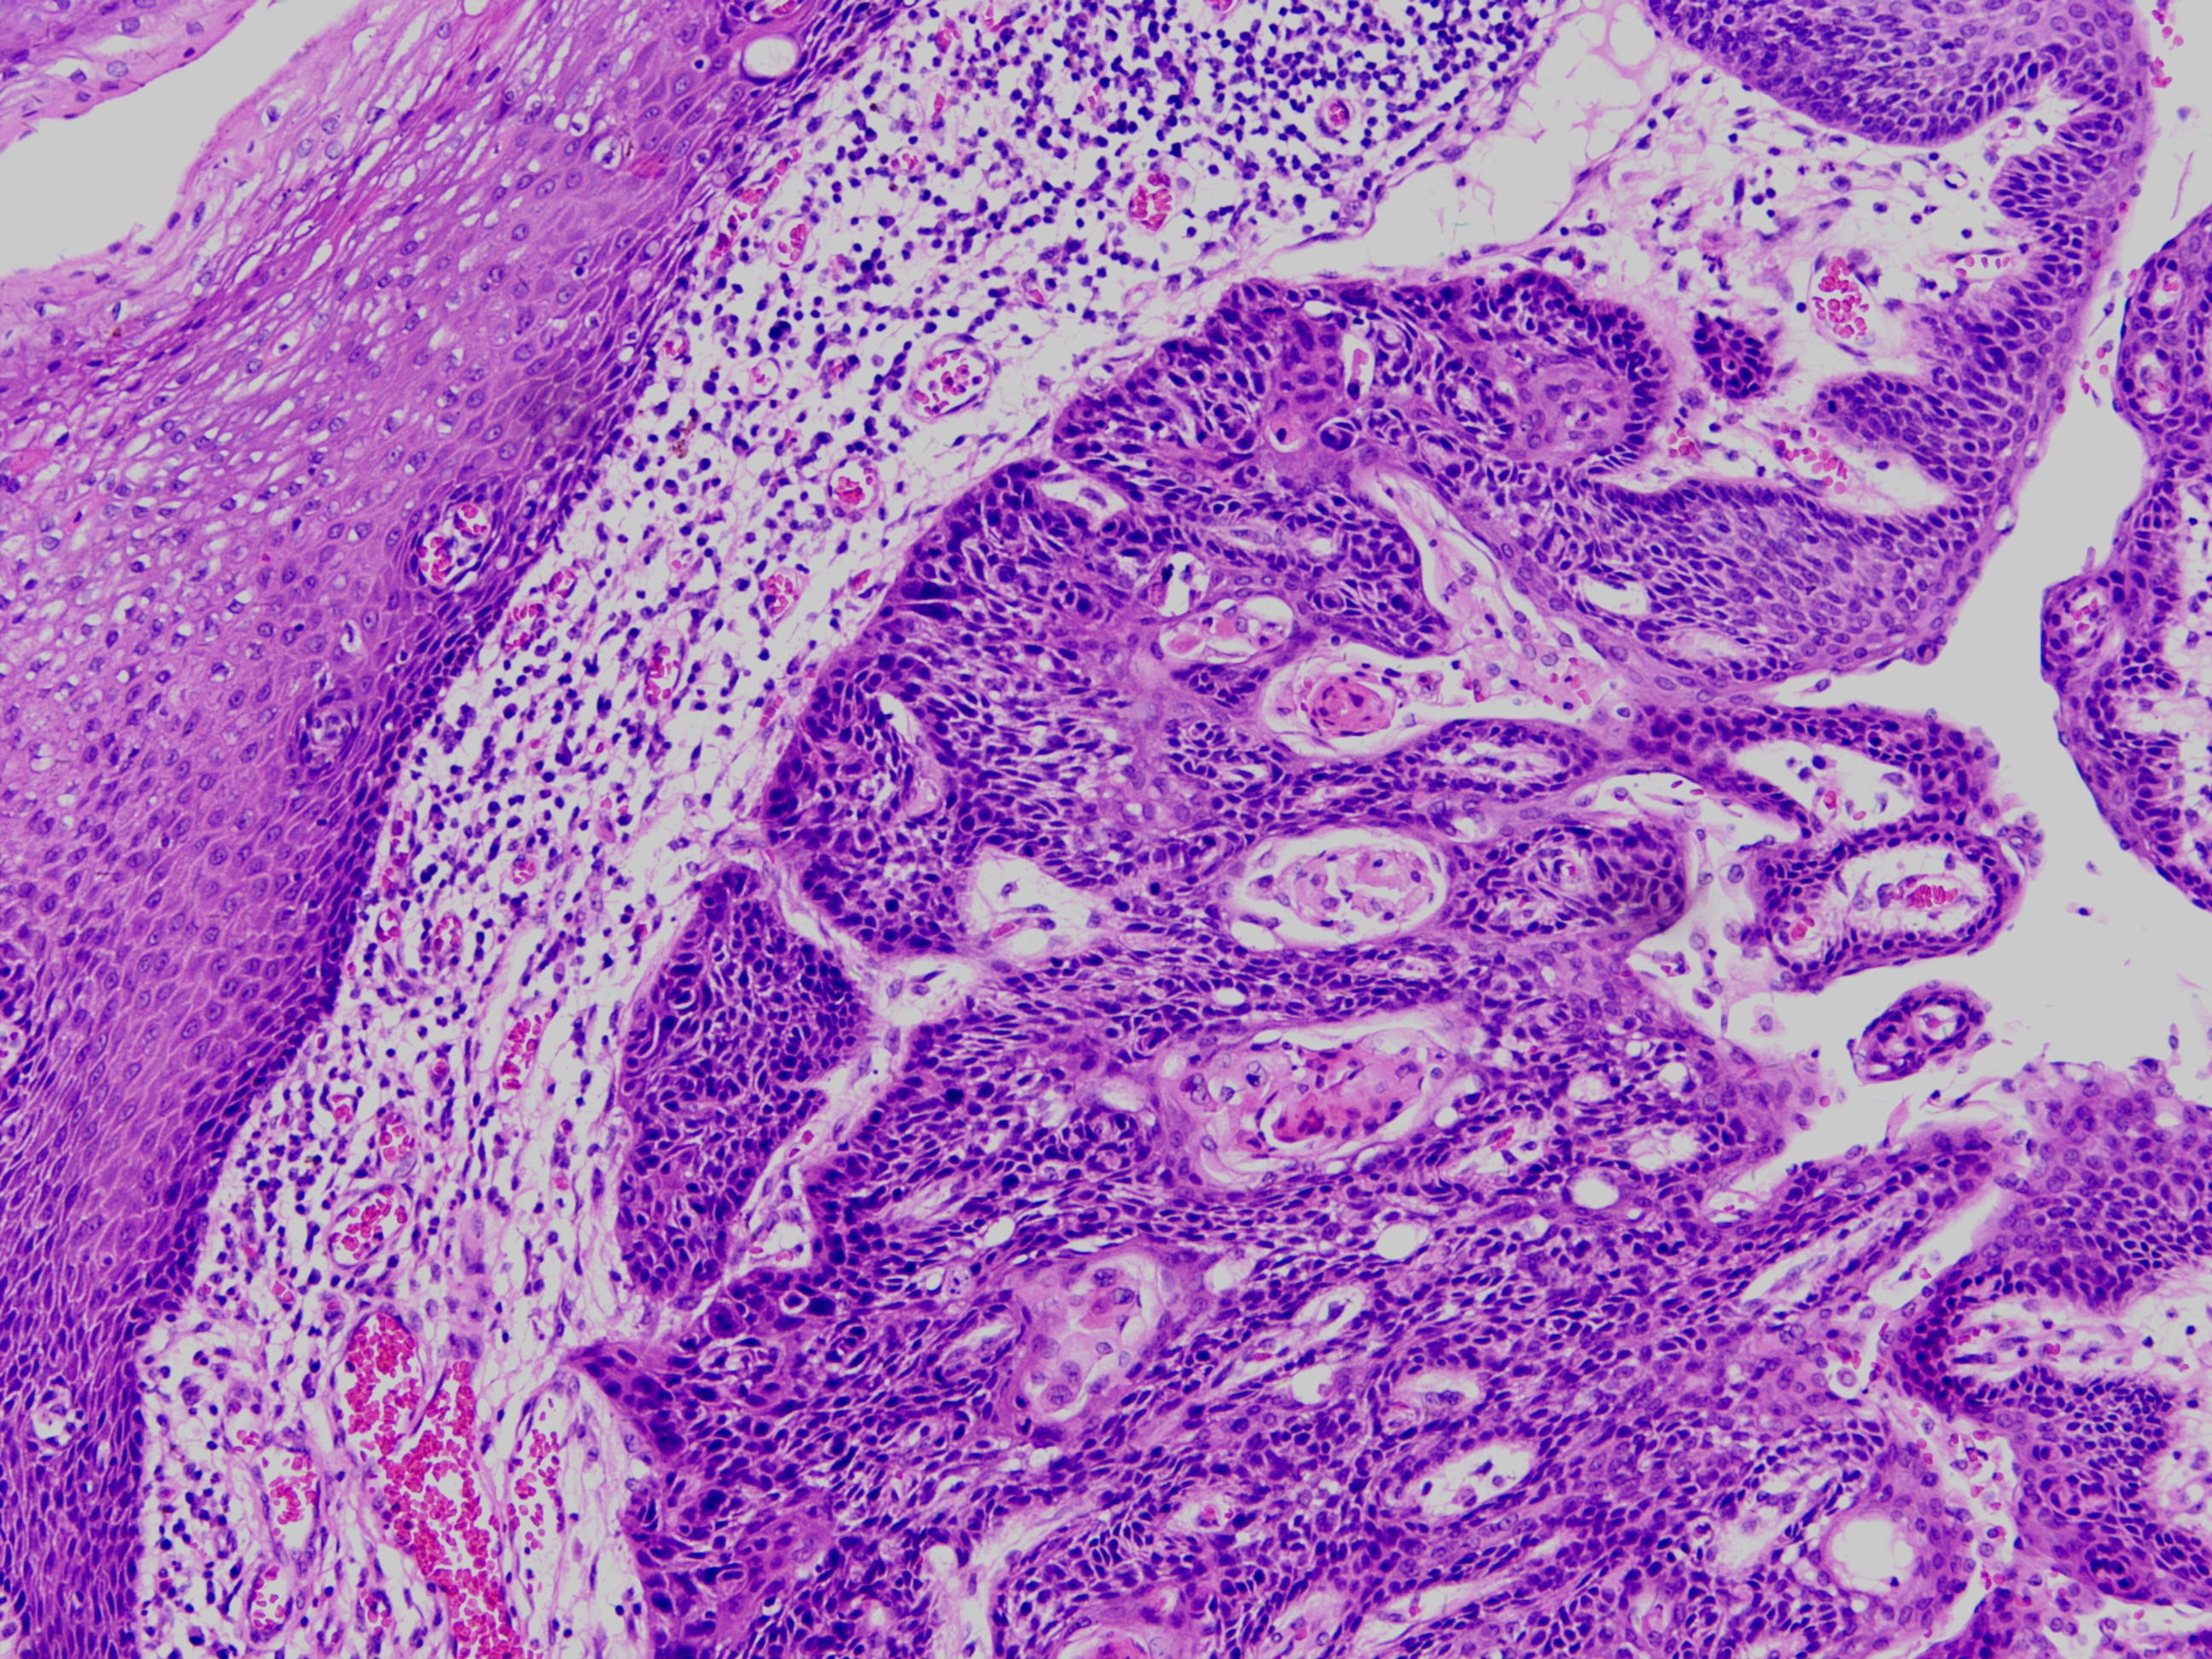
Figure 1. H&E, ×100.
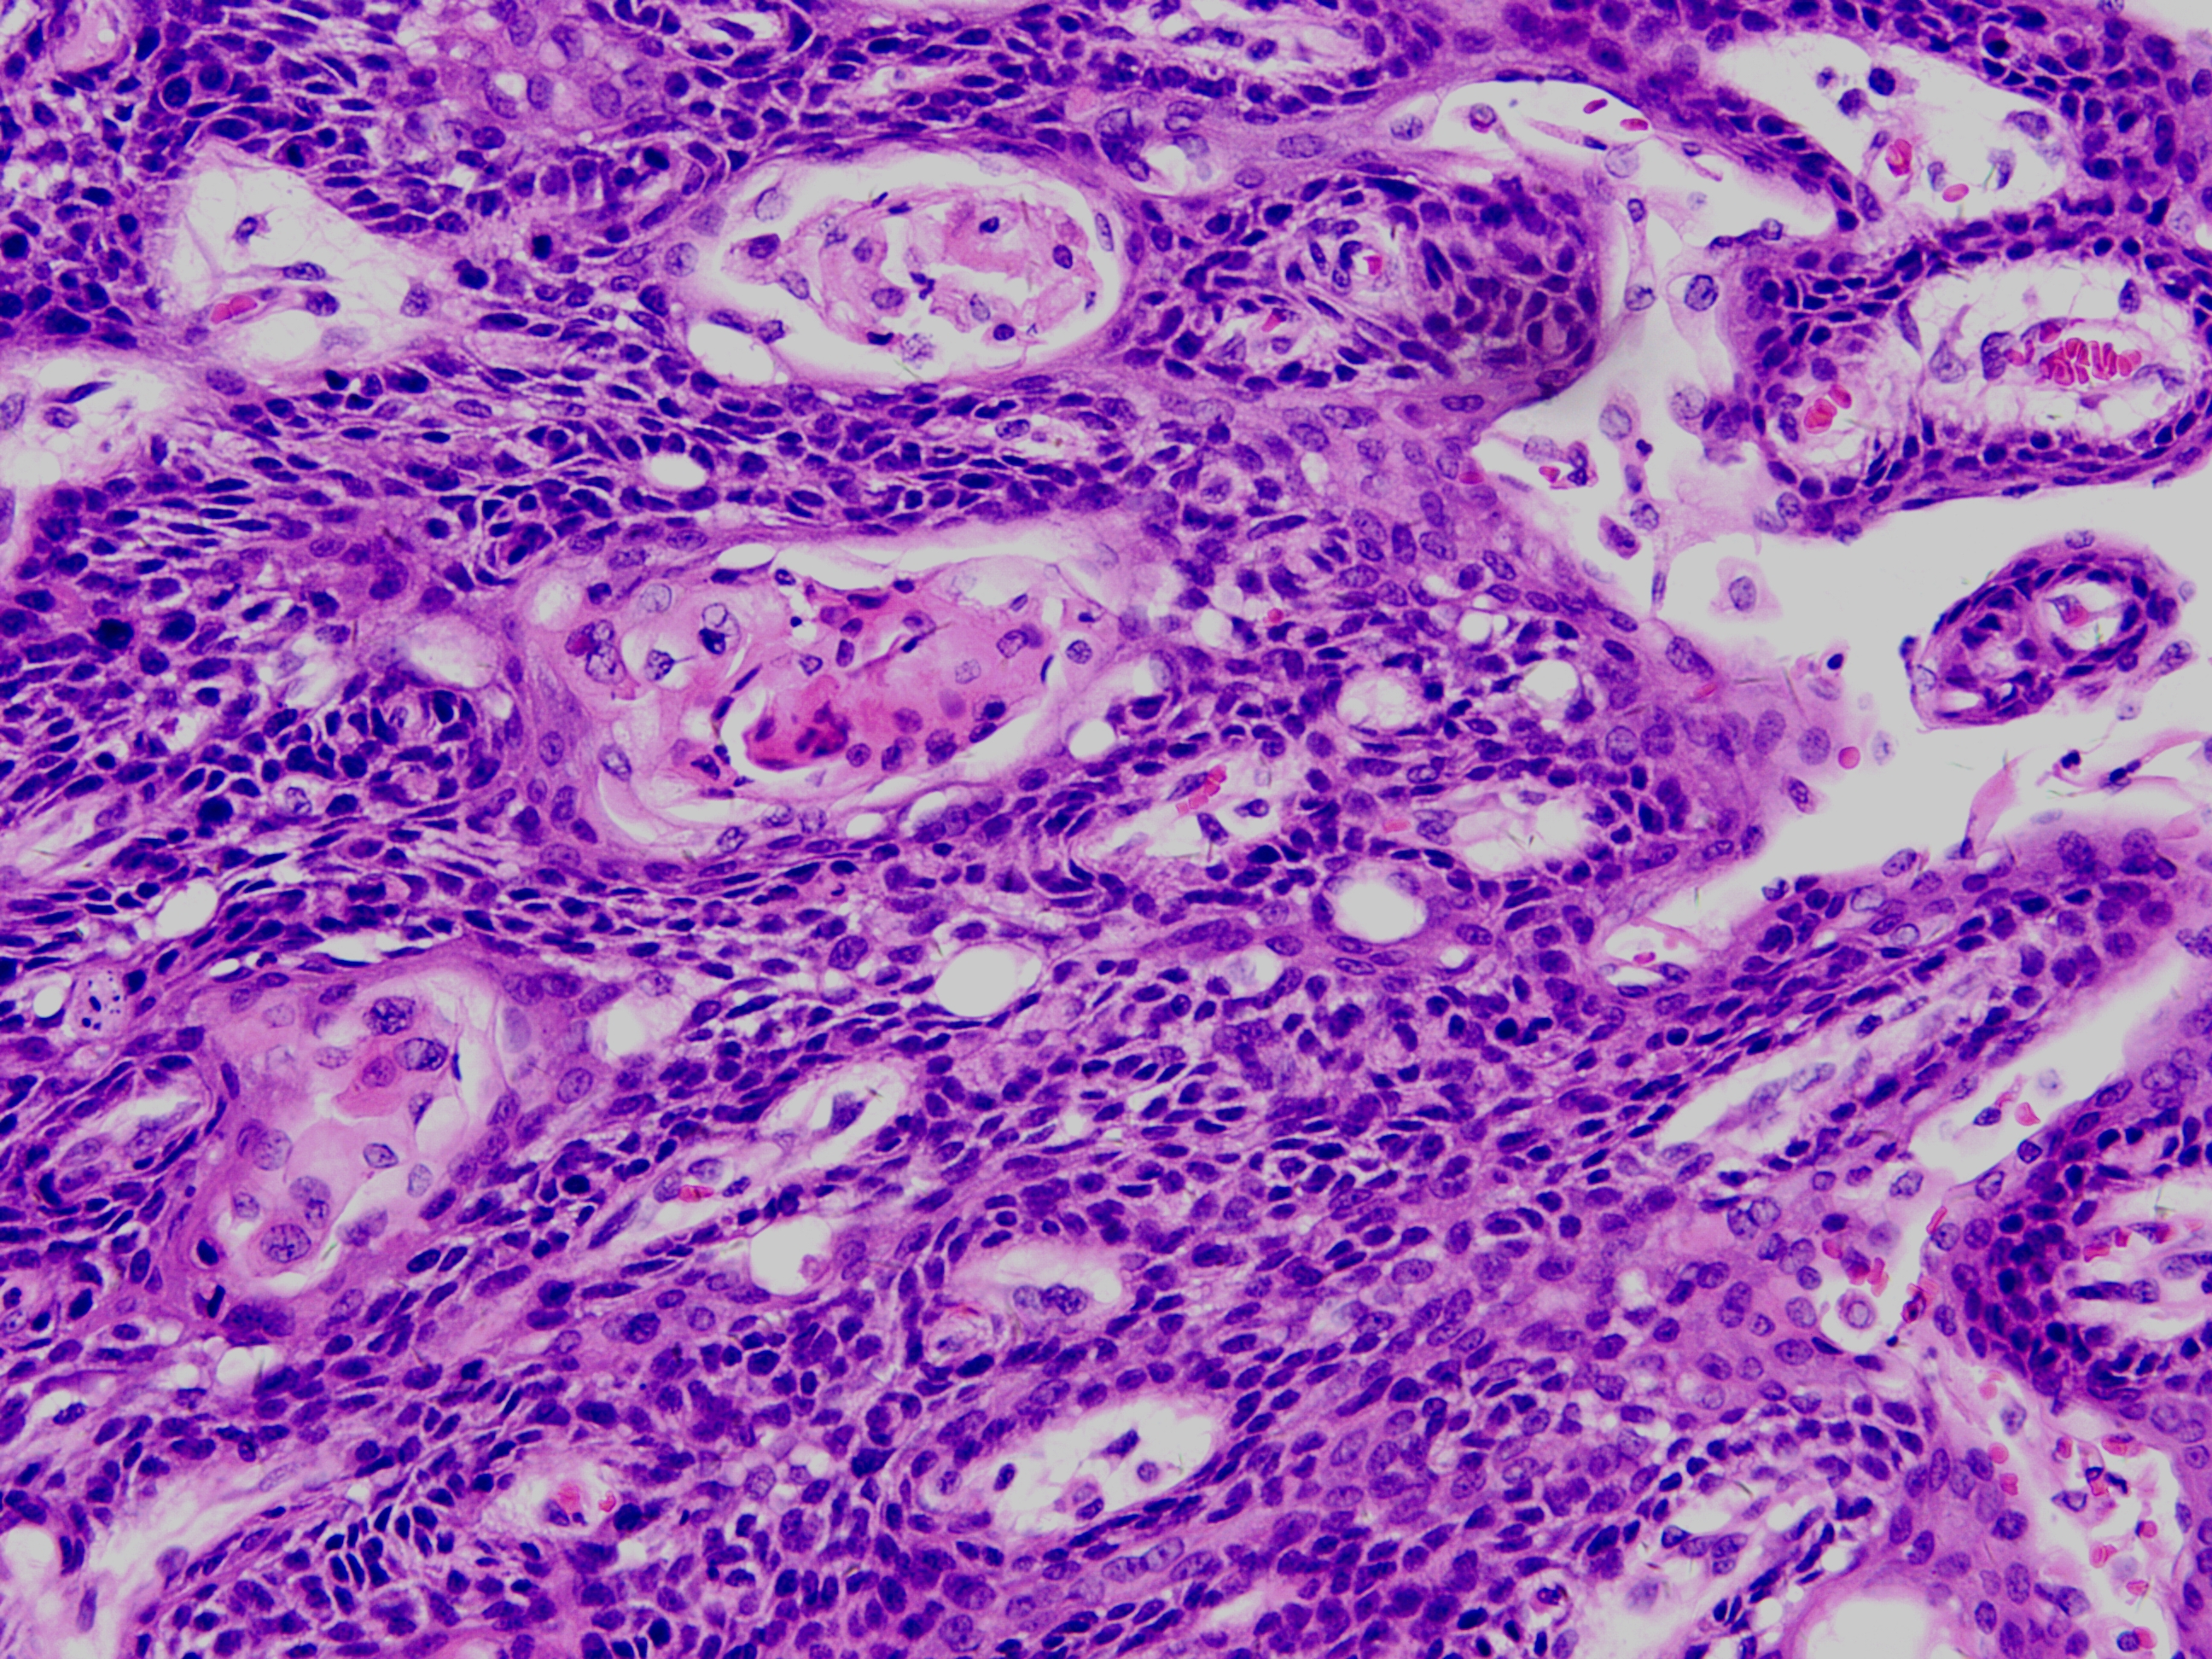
Figure 2. H&E, ×200.
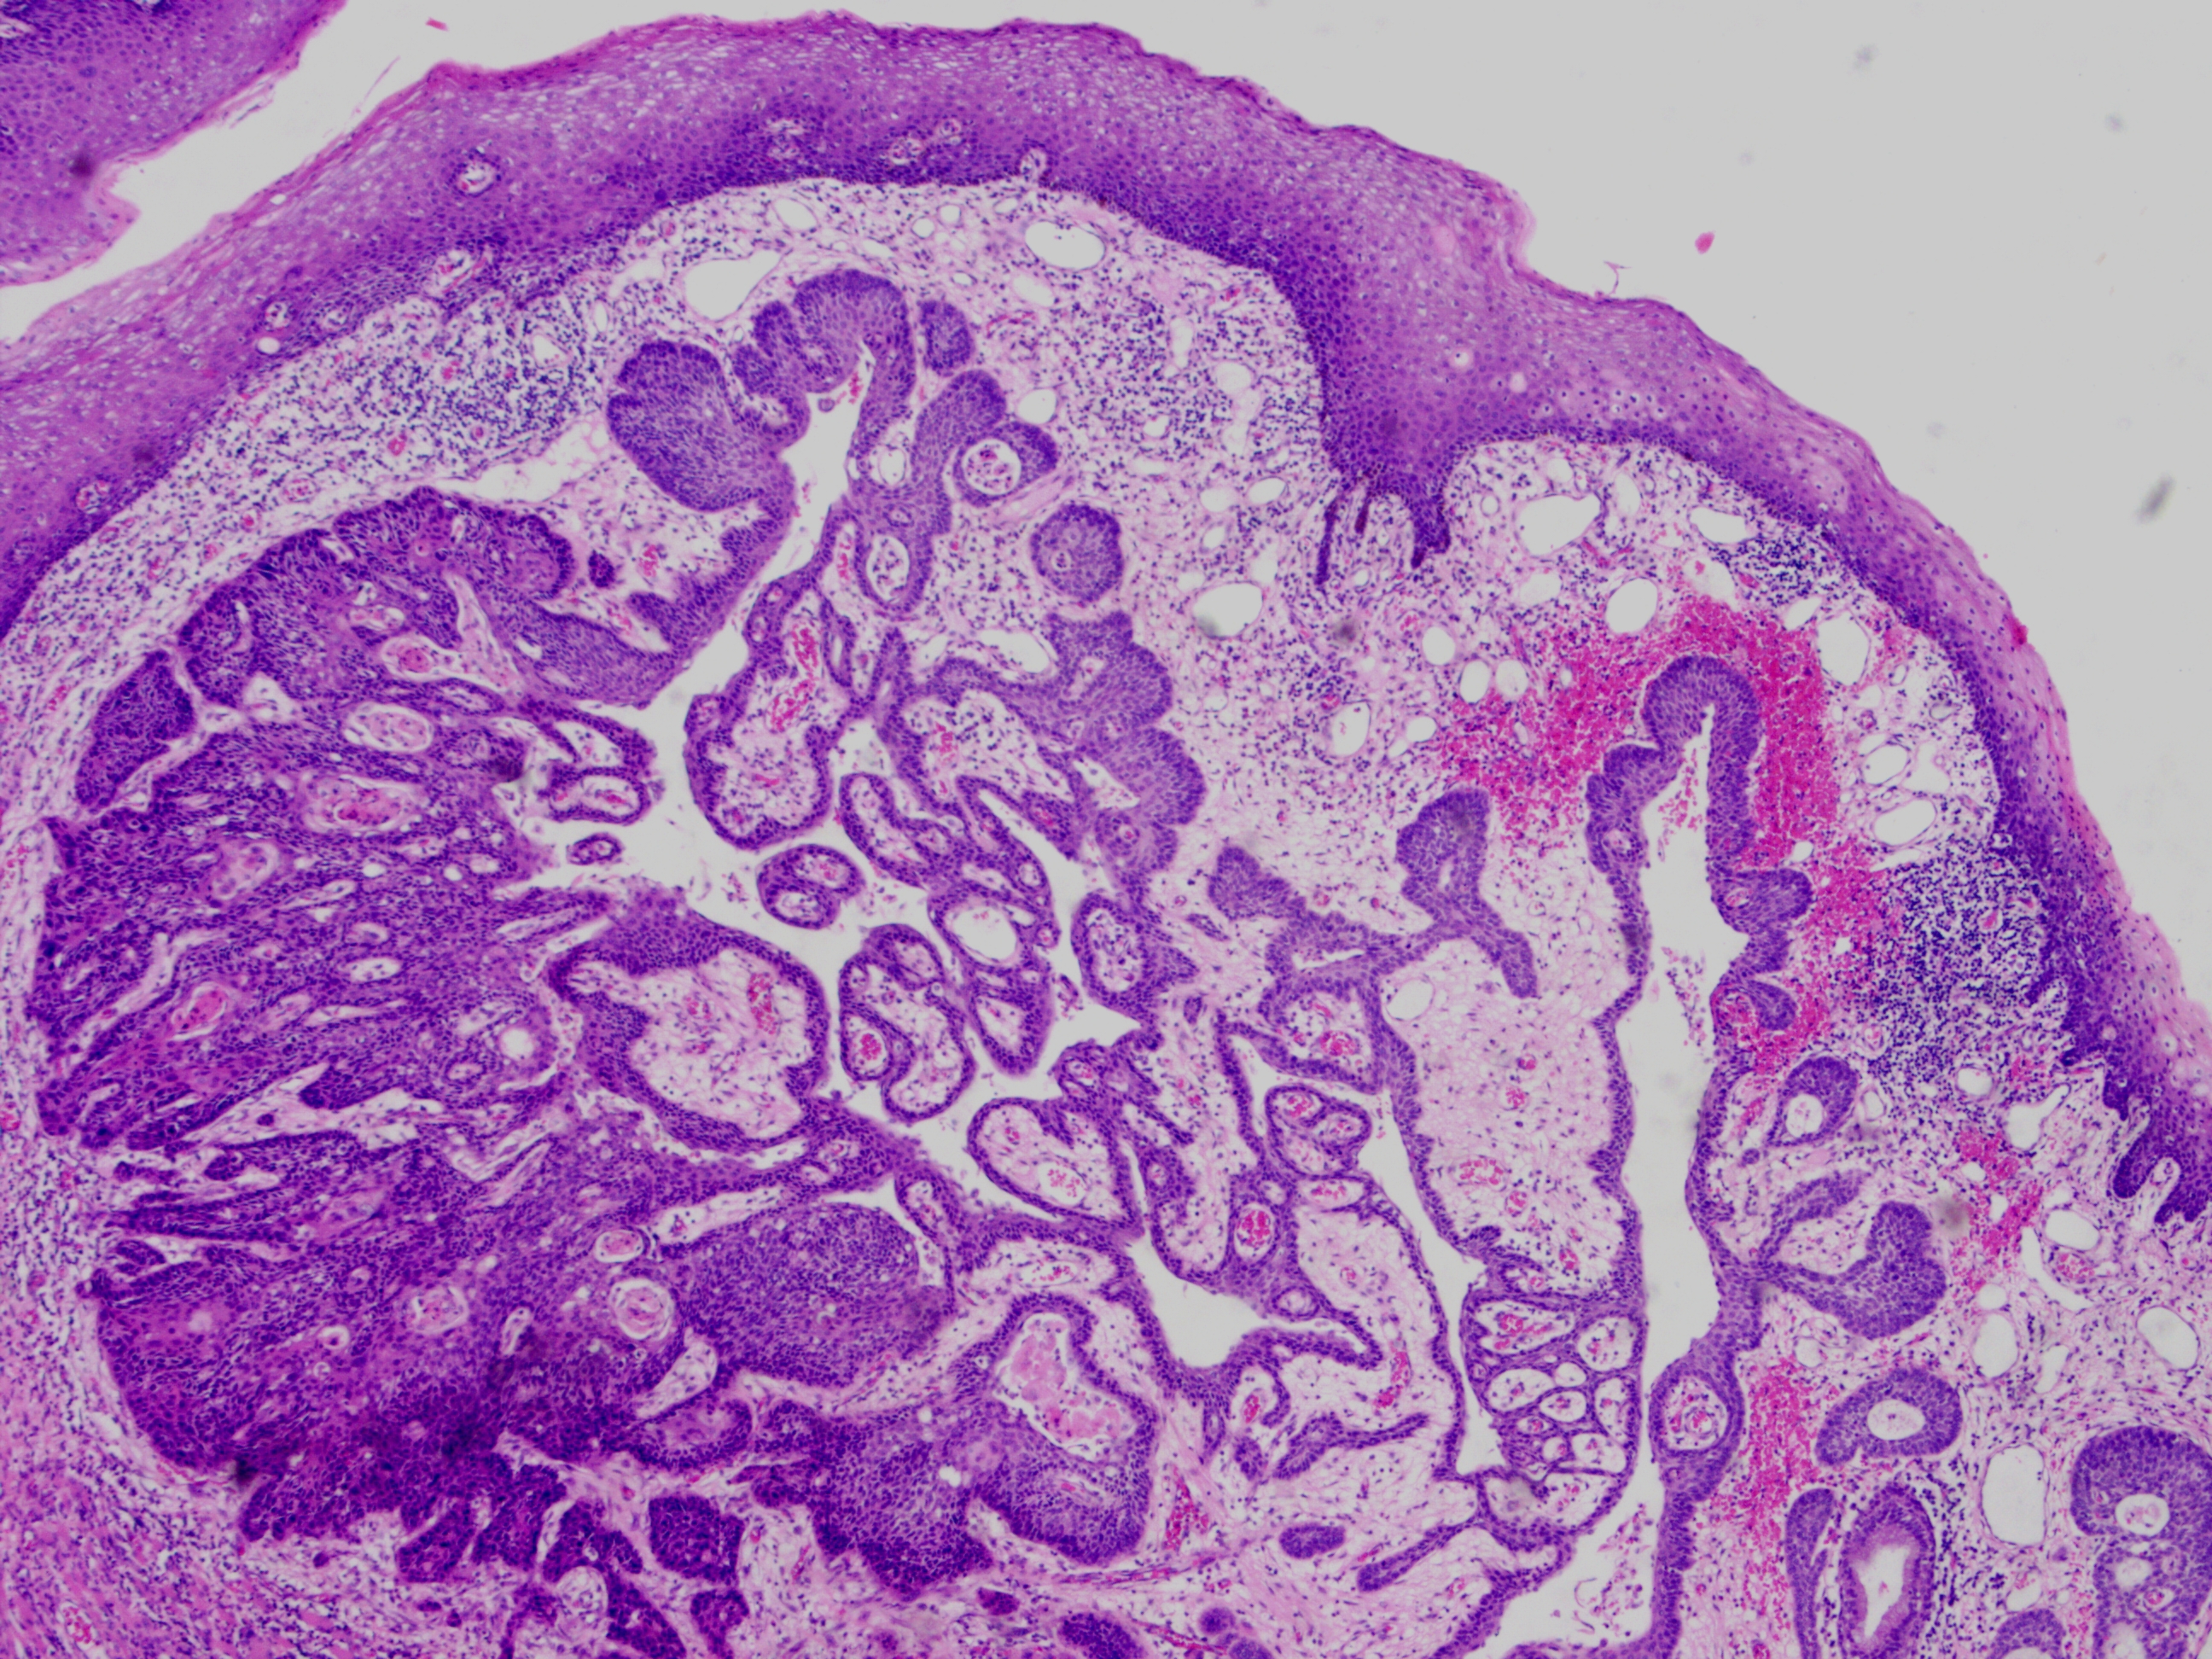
Figure 3. H&E, ×40.
Light microscopy, hematoxylin and eosin stain, tissue from the gingiva or jaw. In view is the lesion.
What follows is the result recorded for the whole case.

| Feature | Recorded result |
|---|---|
| Diagnosis | squamous cell carcinoma |
| Tumor differentiation | moderately differentiated |